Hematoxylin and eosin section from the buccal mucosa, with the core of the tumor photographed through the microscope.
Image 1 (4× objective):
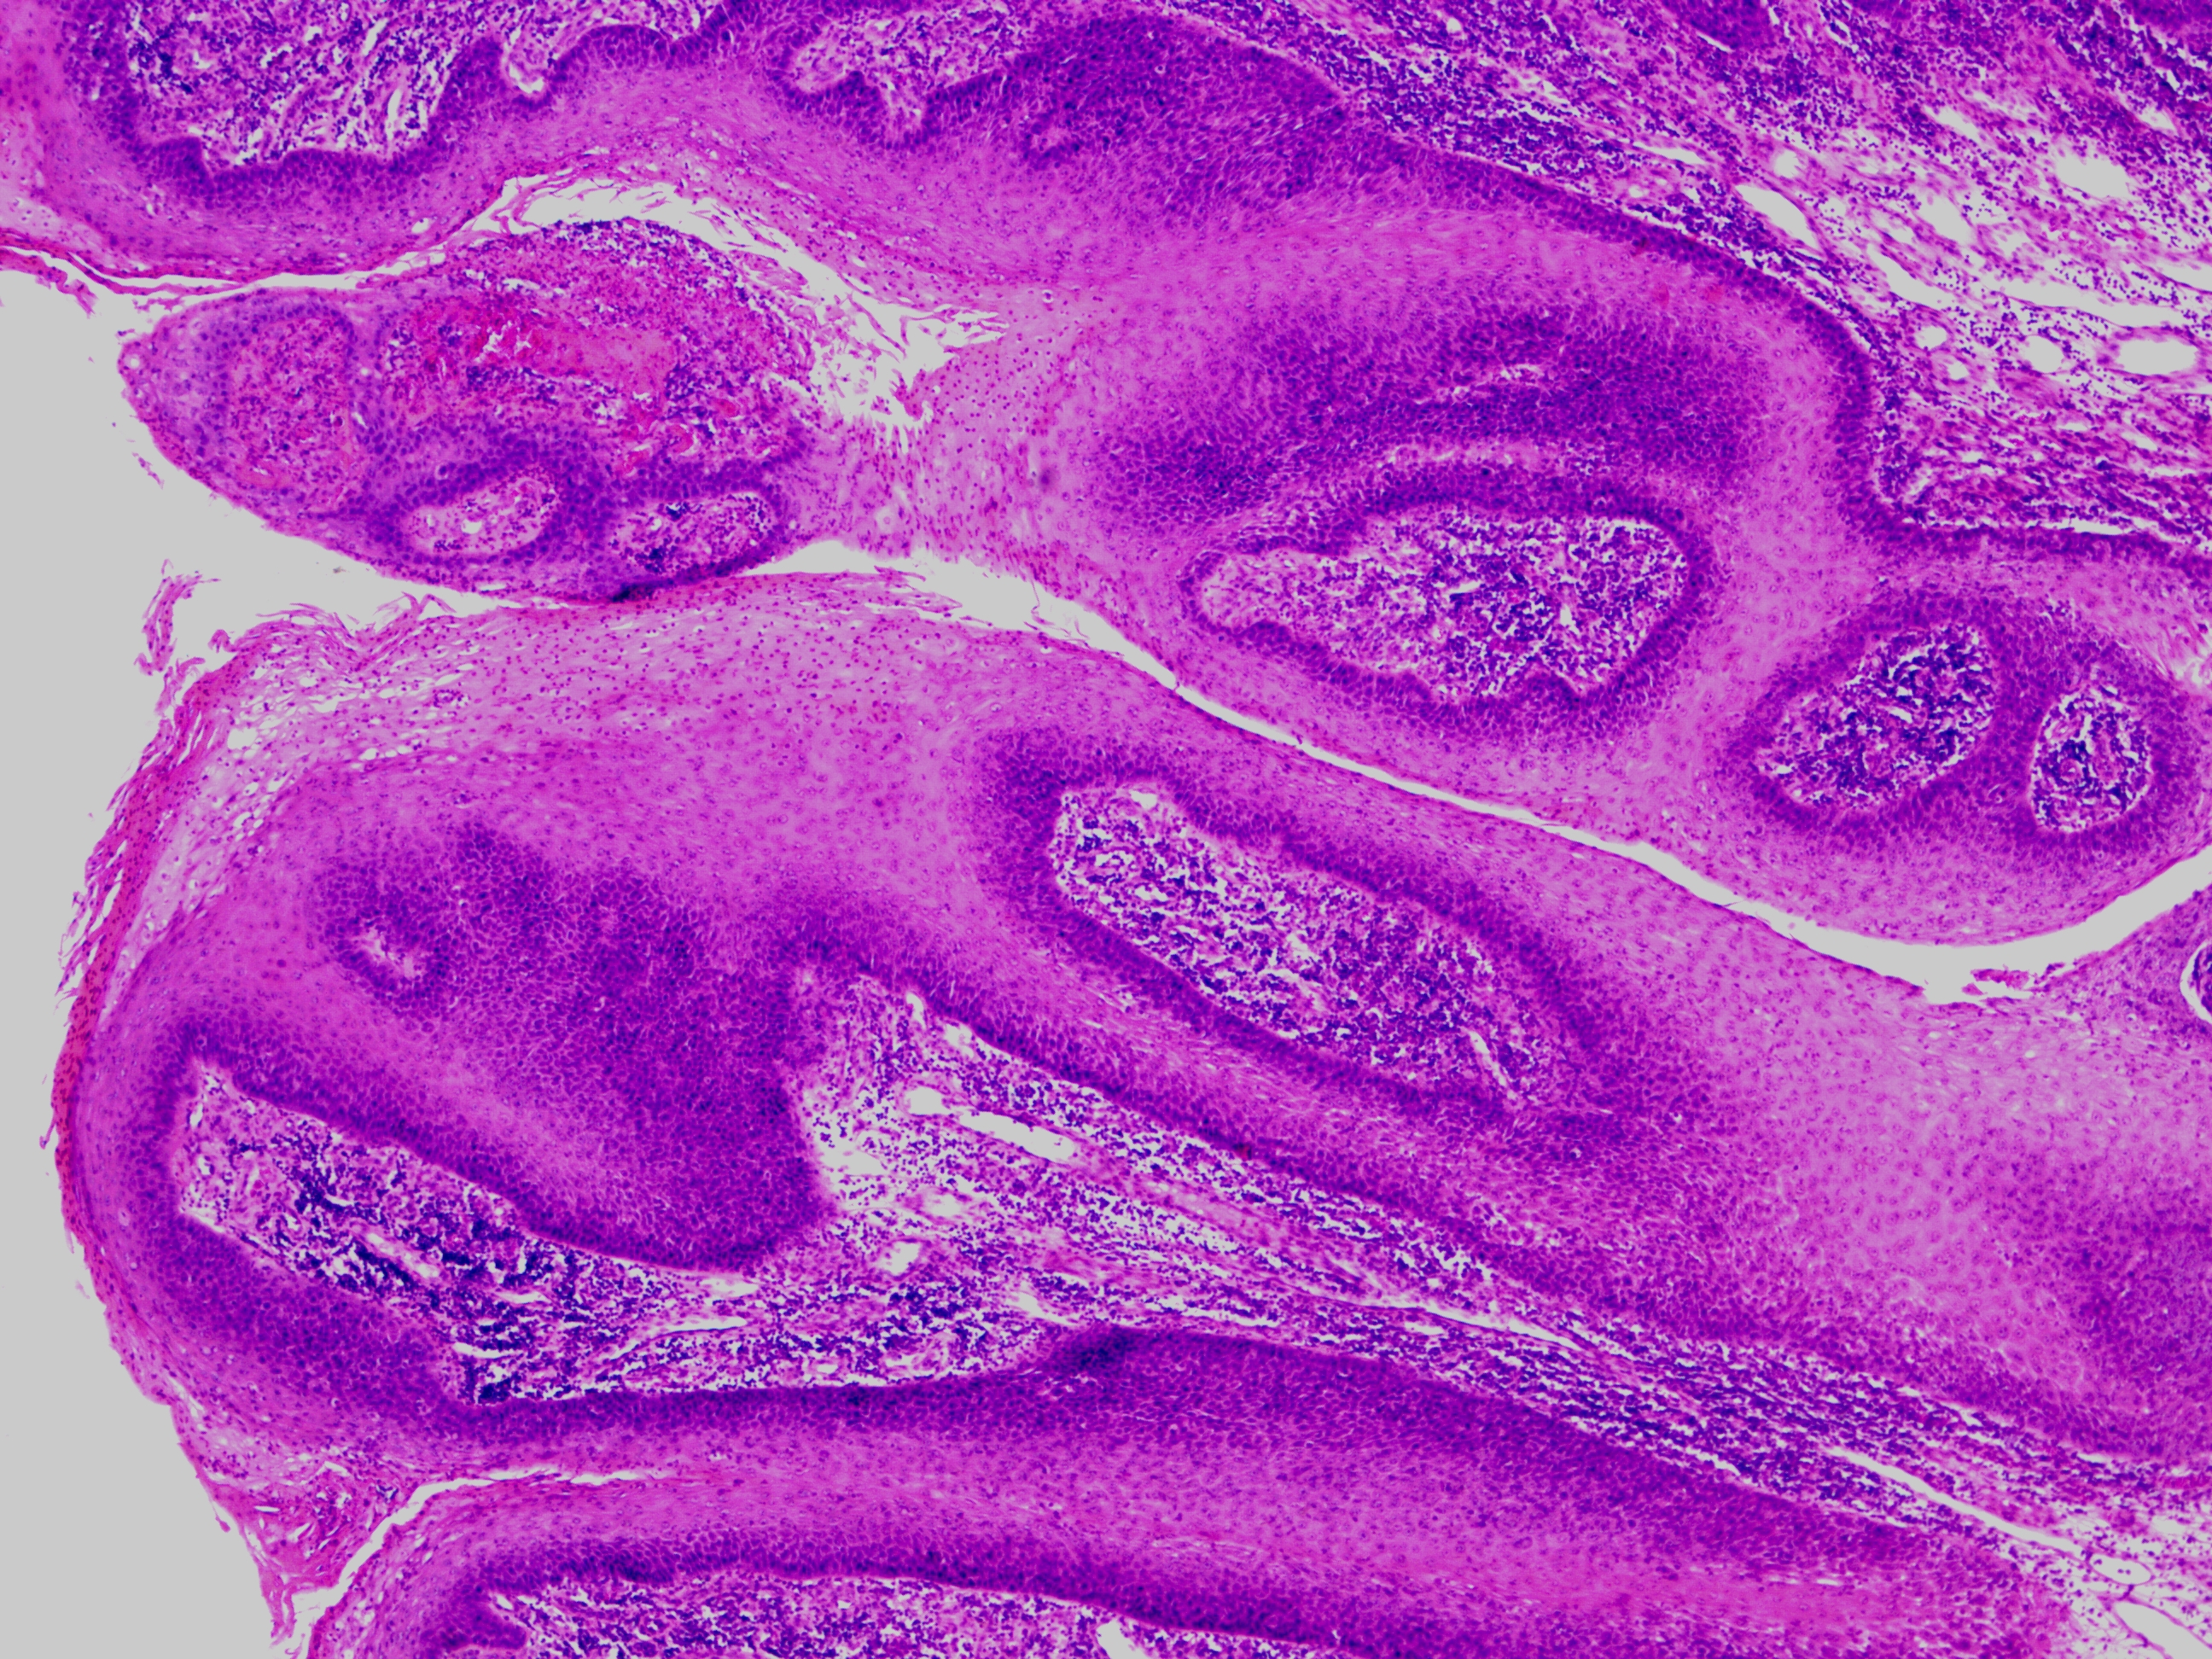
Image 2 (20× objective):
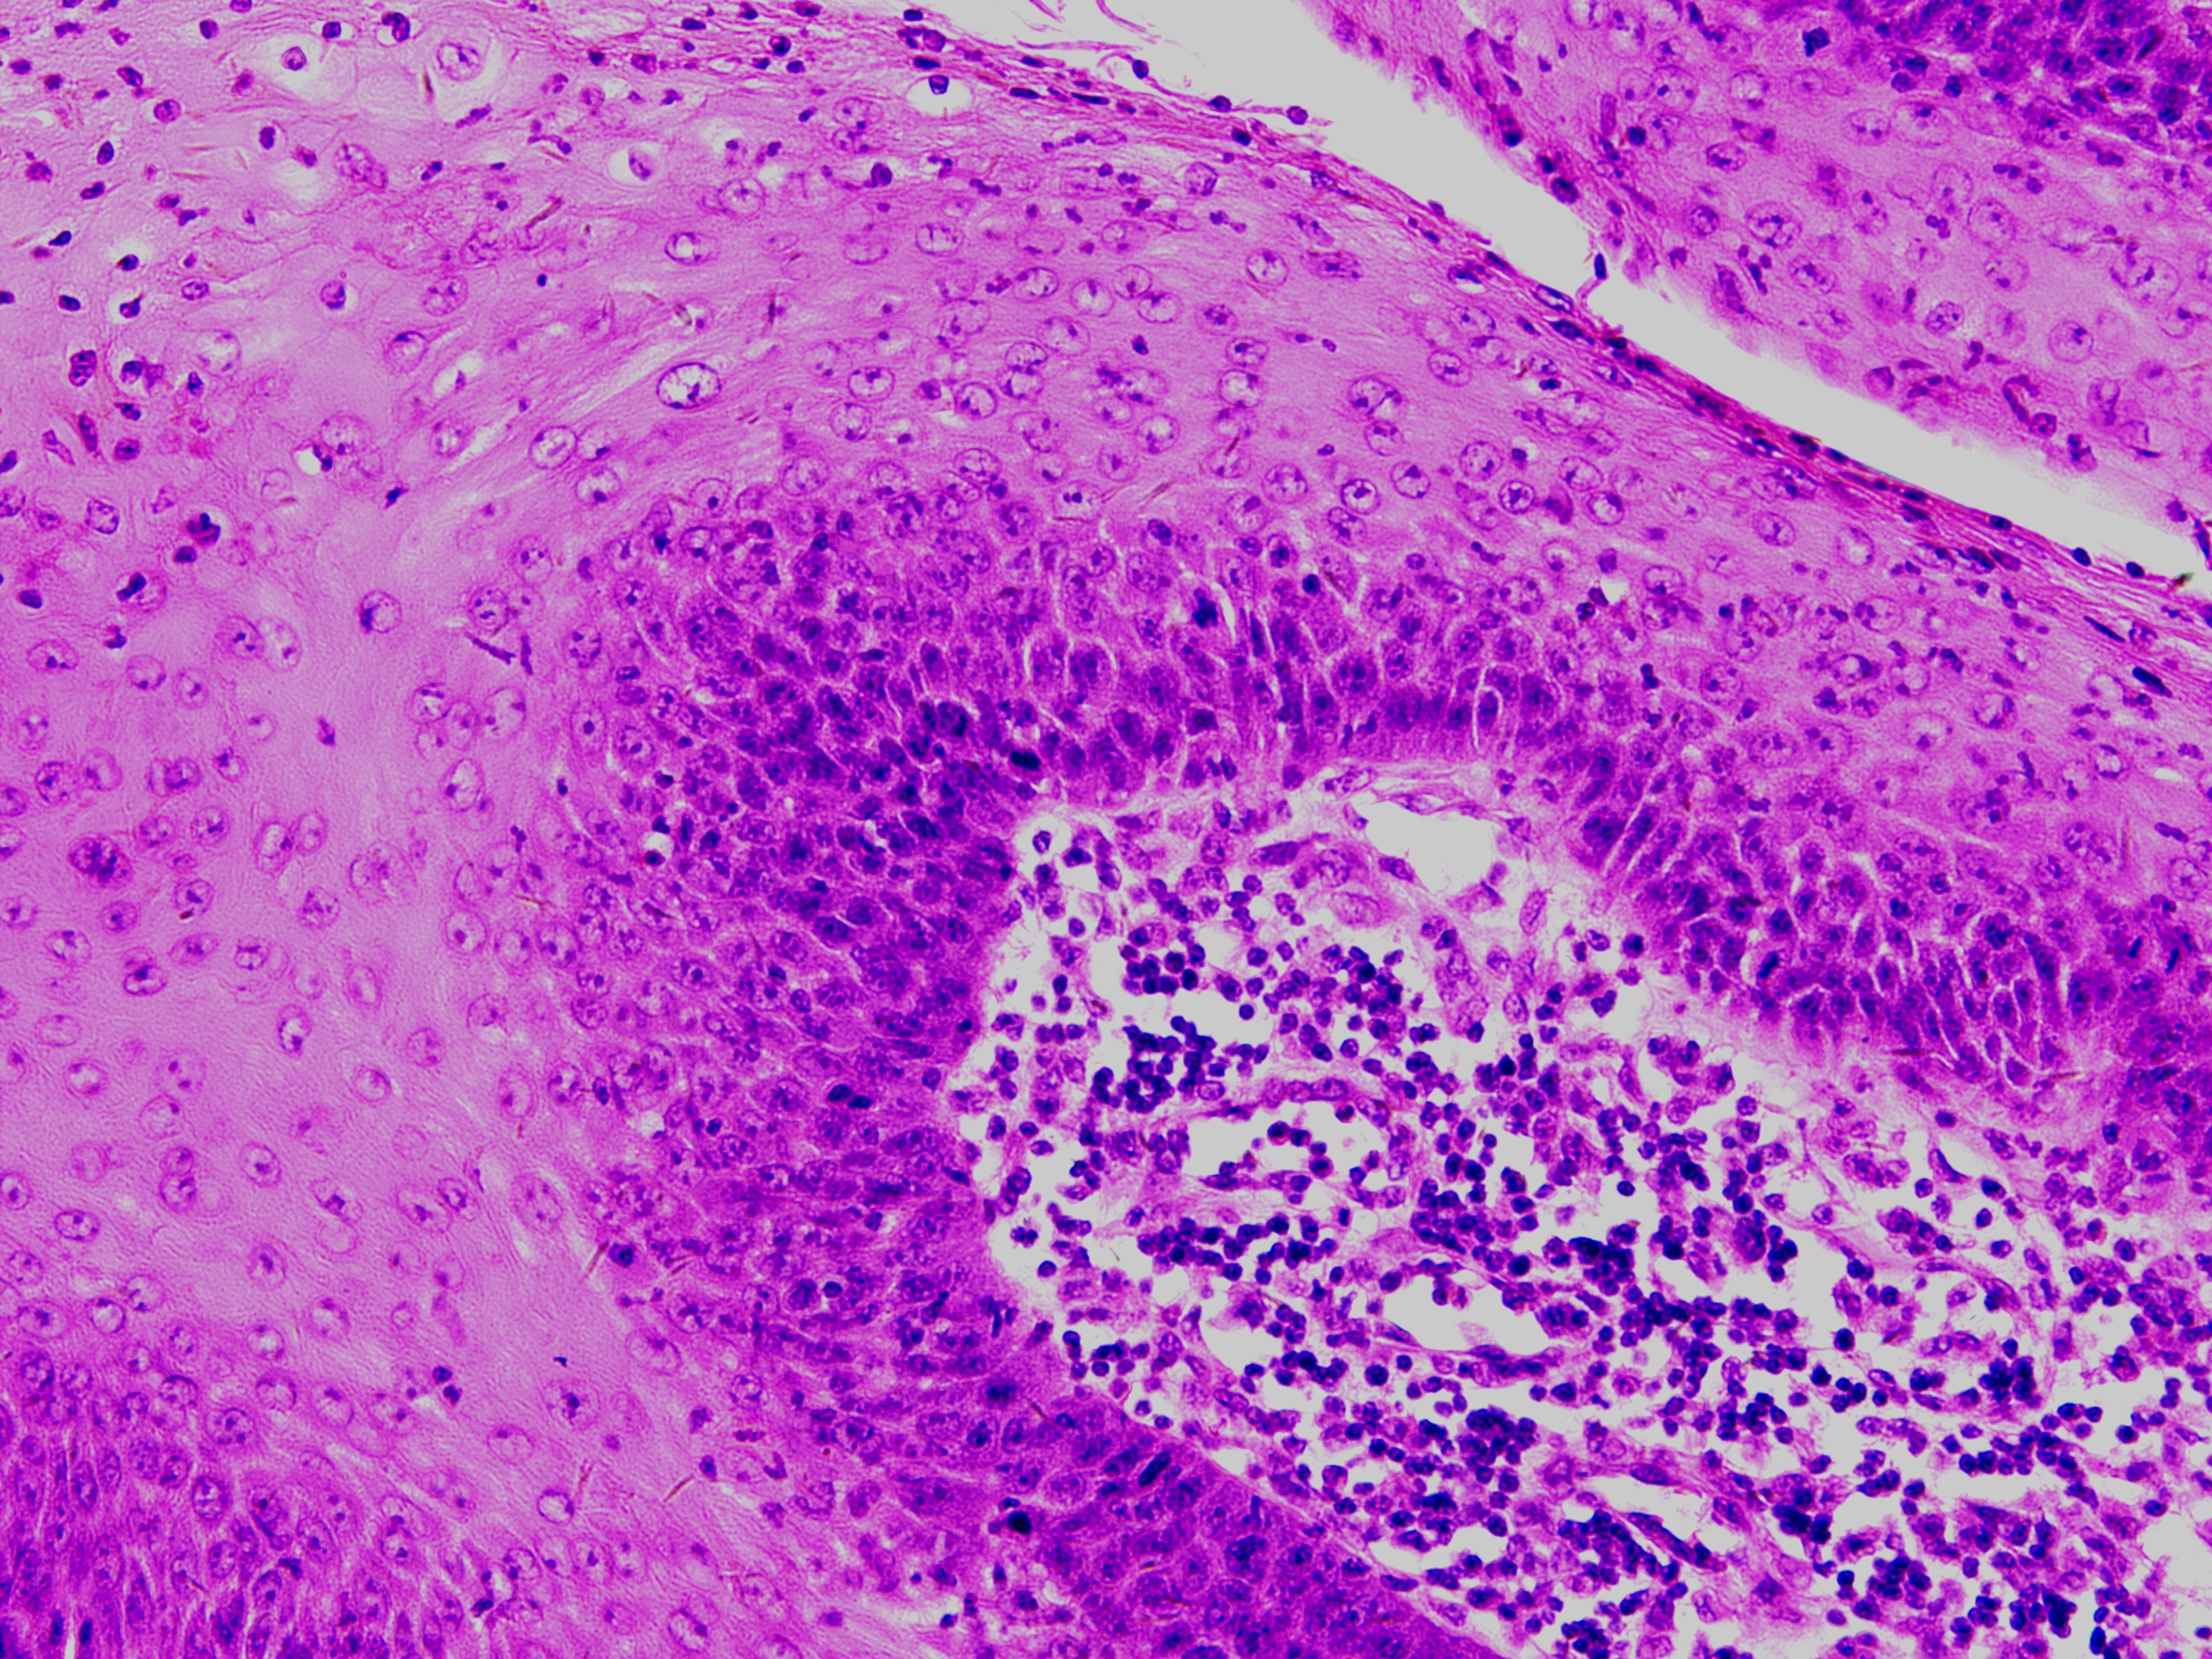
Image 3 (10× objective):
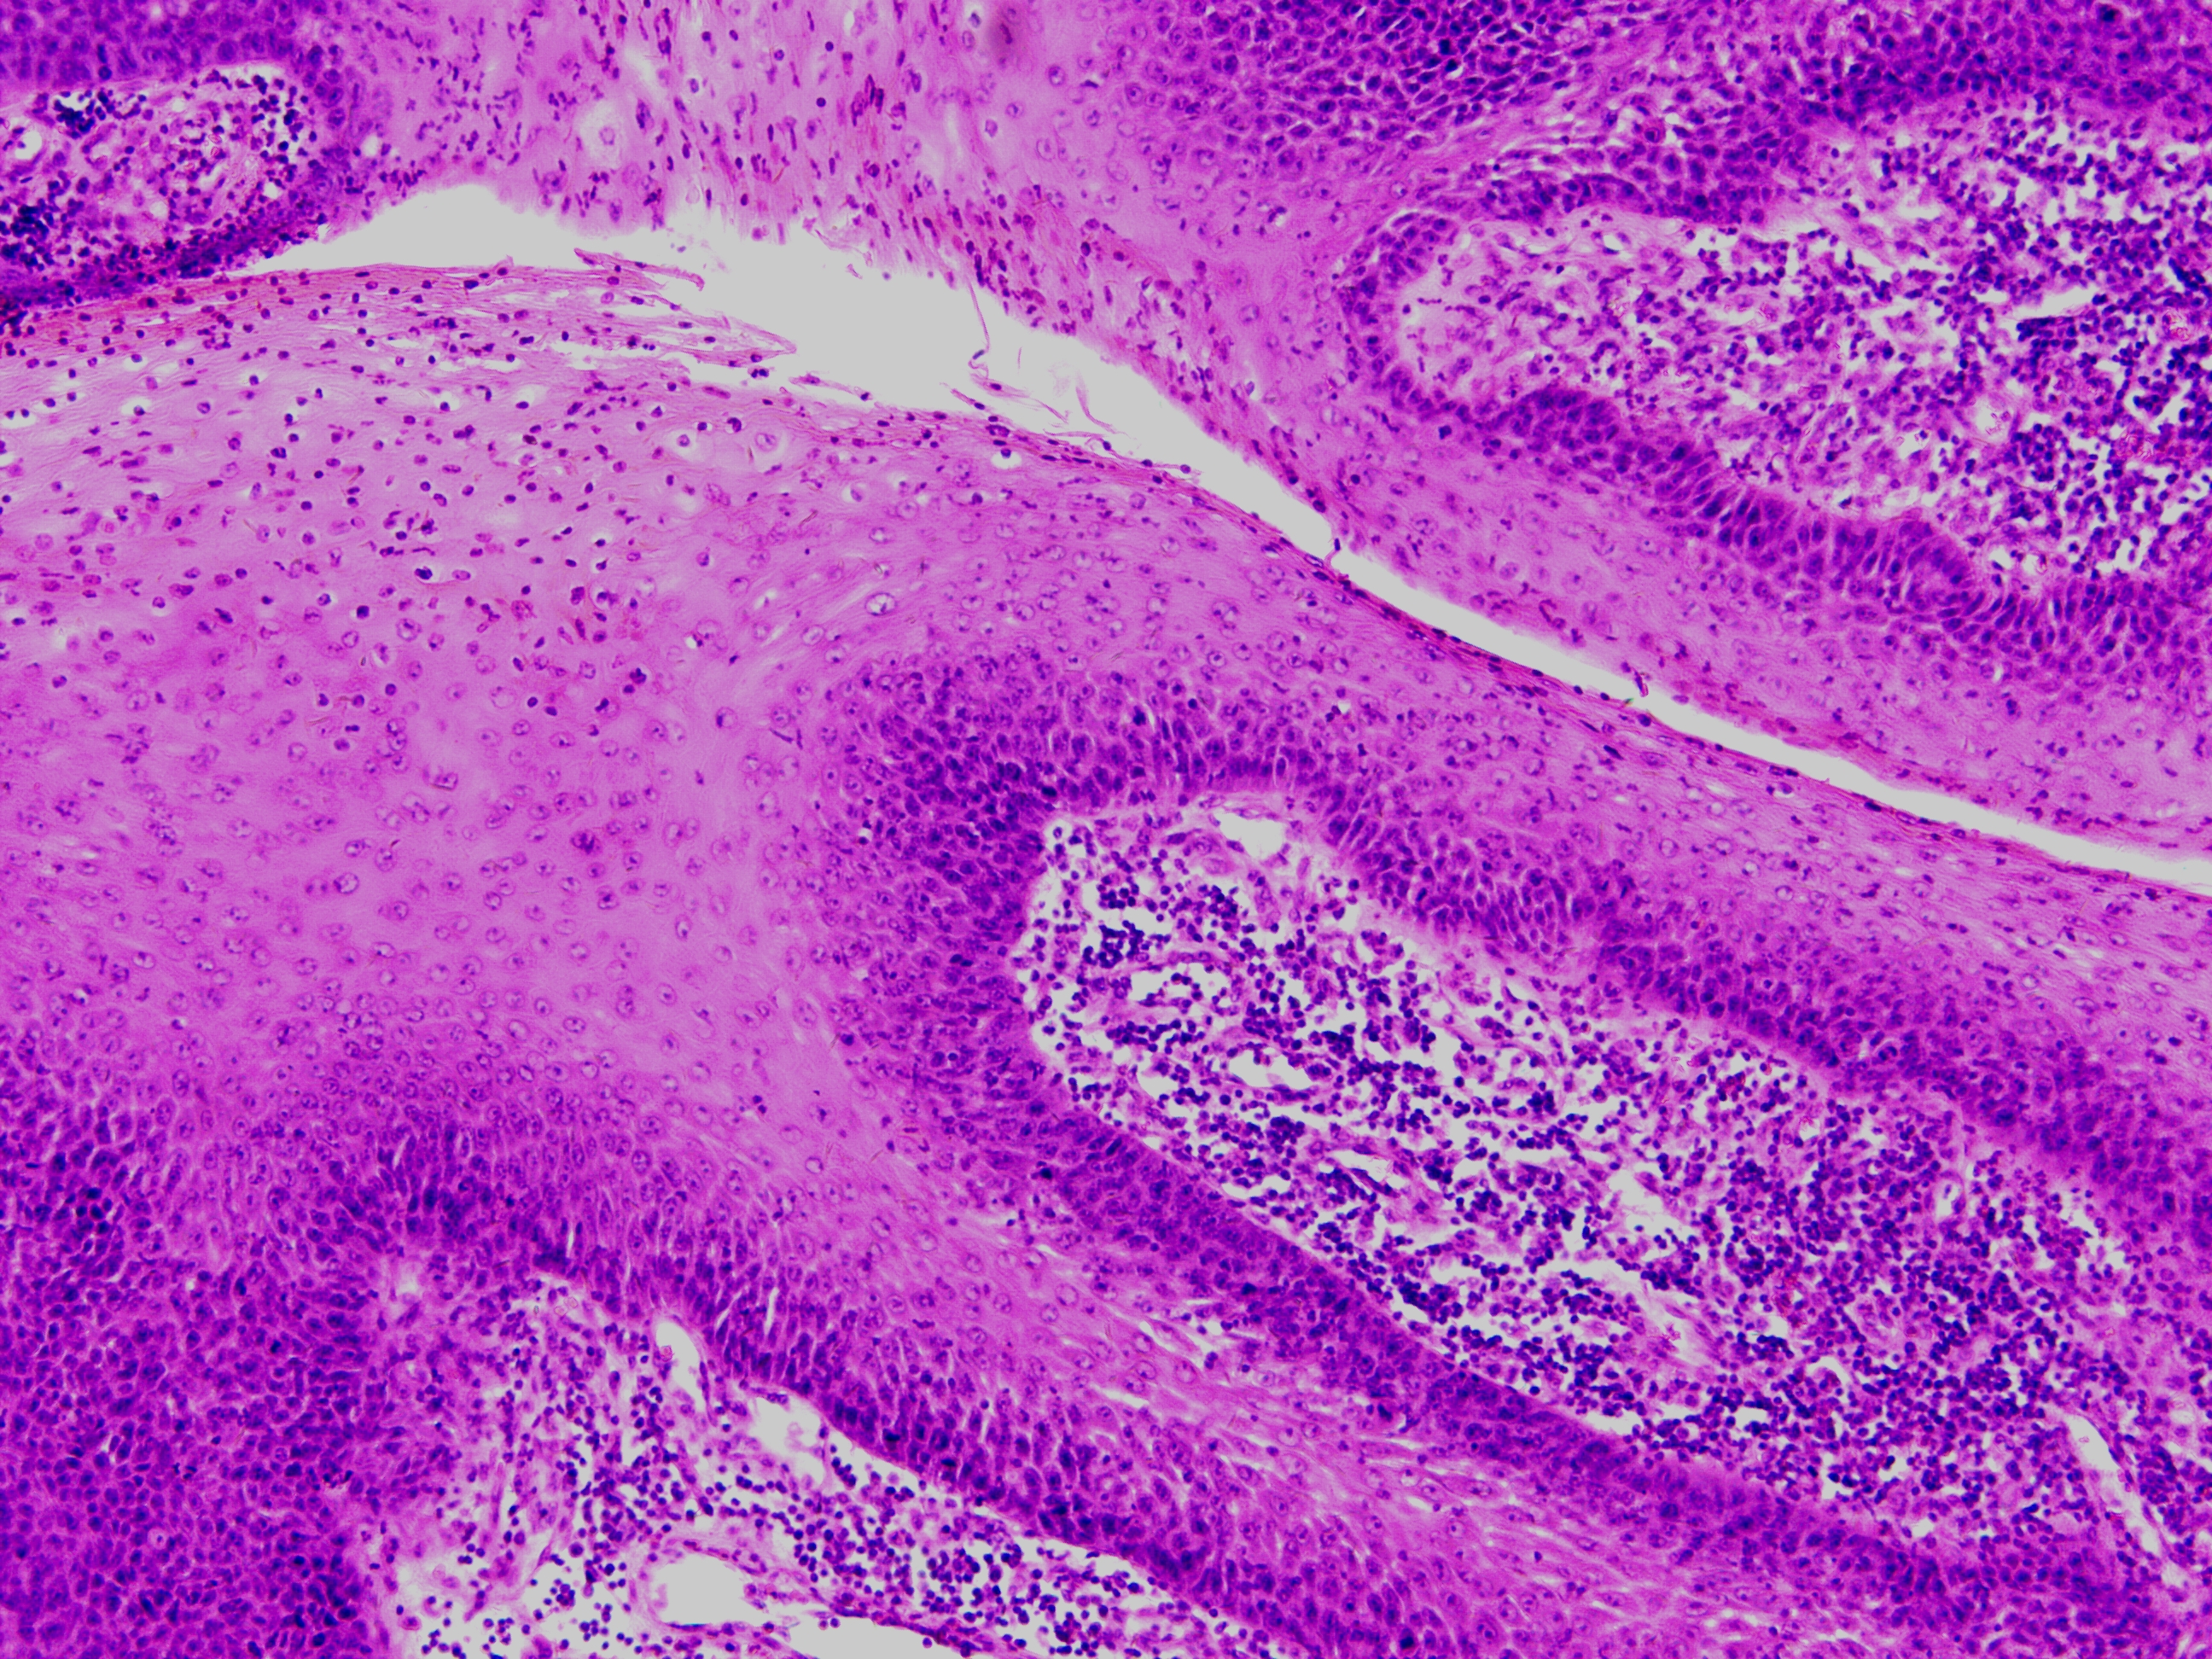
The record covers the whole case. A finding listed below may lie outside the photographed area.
The recorded diagnosis is well differentiated squamous cell carcinoma of the inner cheek. The record does not list perineural invasion, intravascular tumor emboli or metastasis to head and neck lymph nodes. The record gives the surgical margin as clear of tumor.